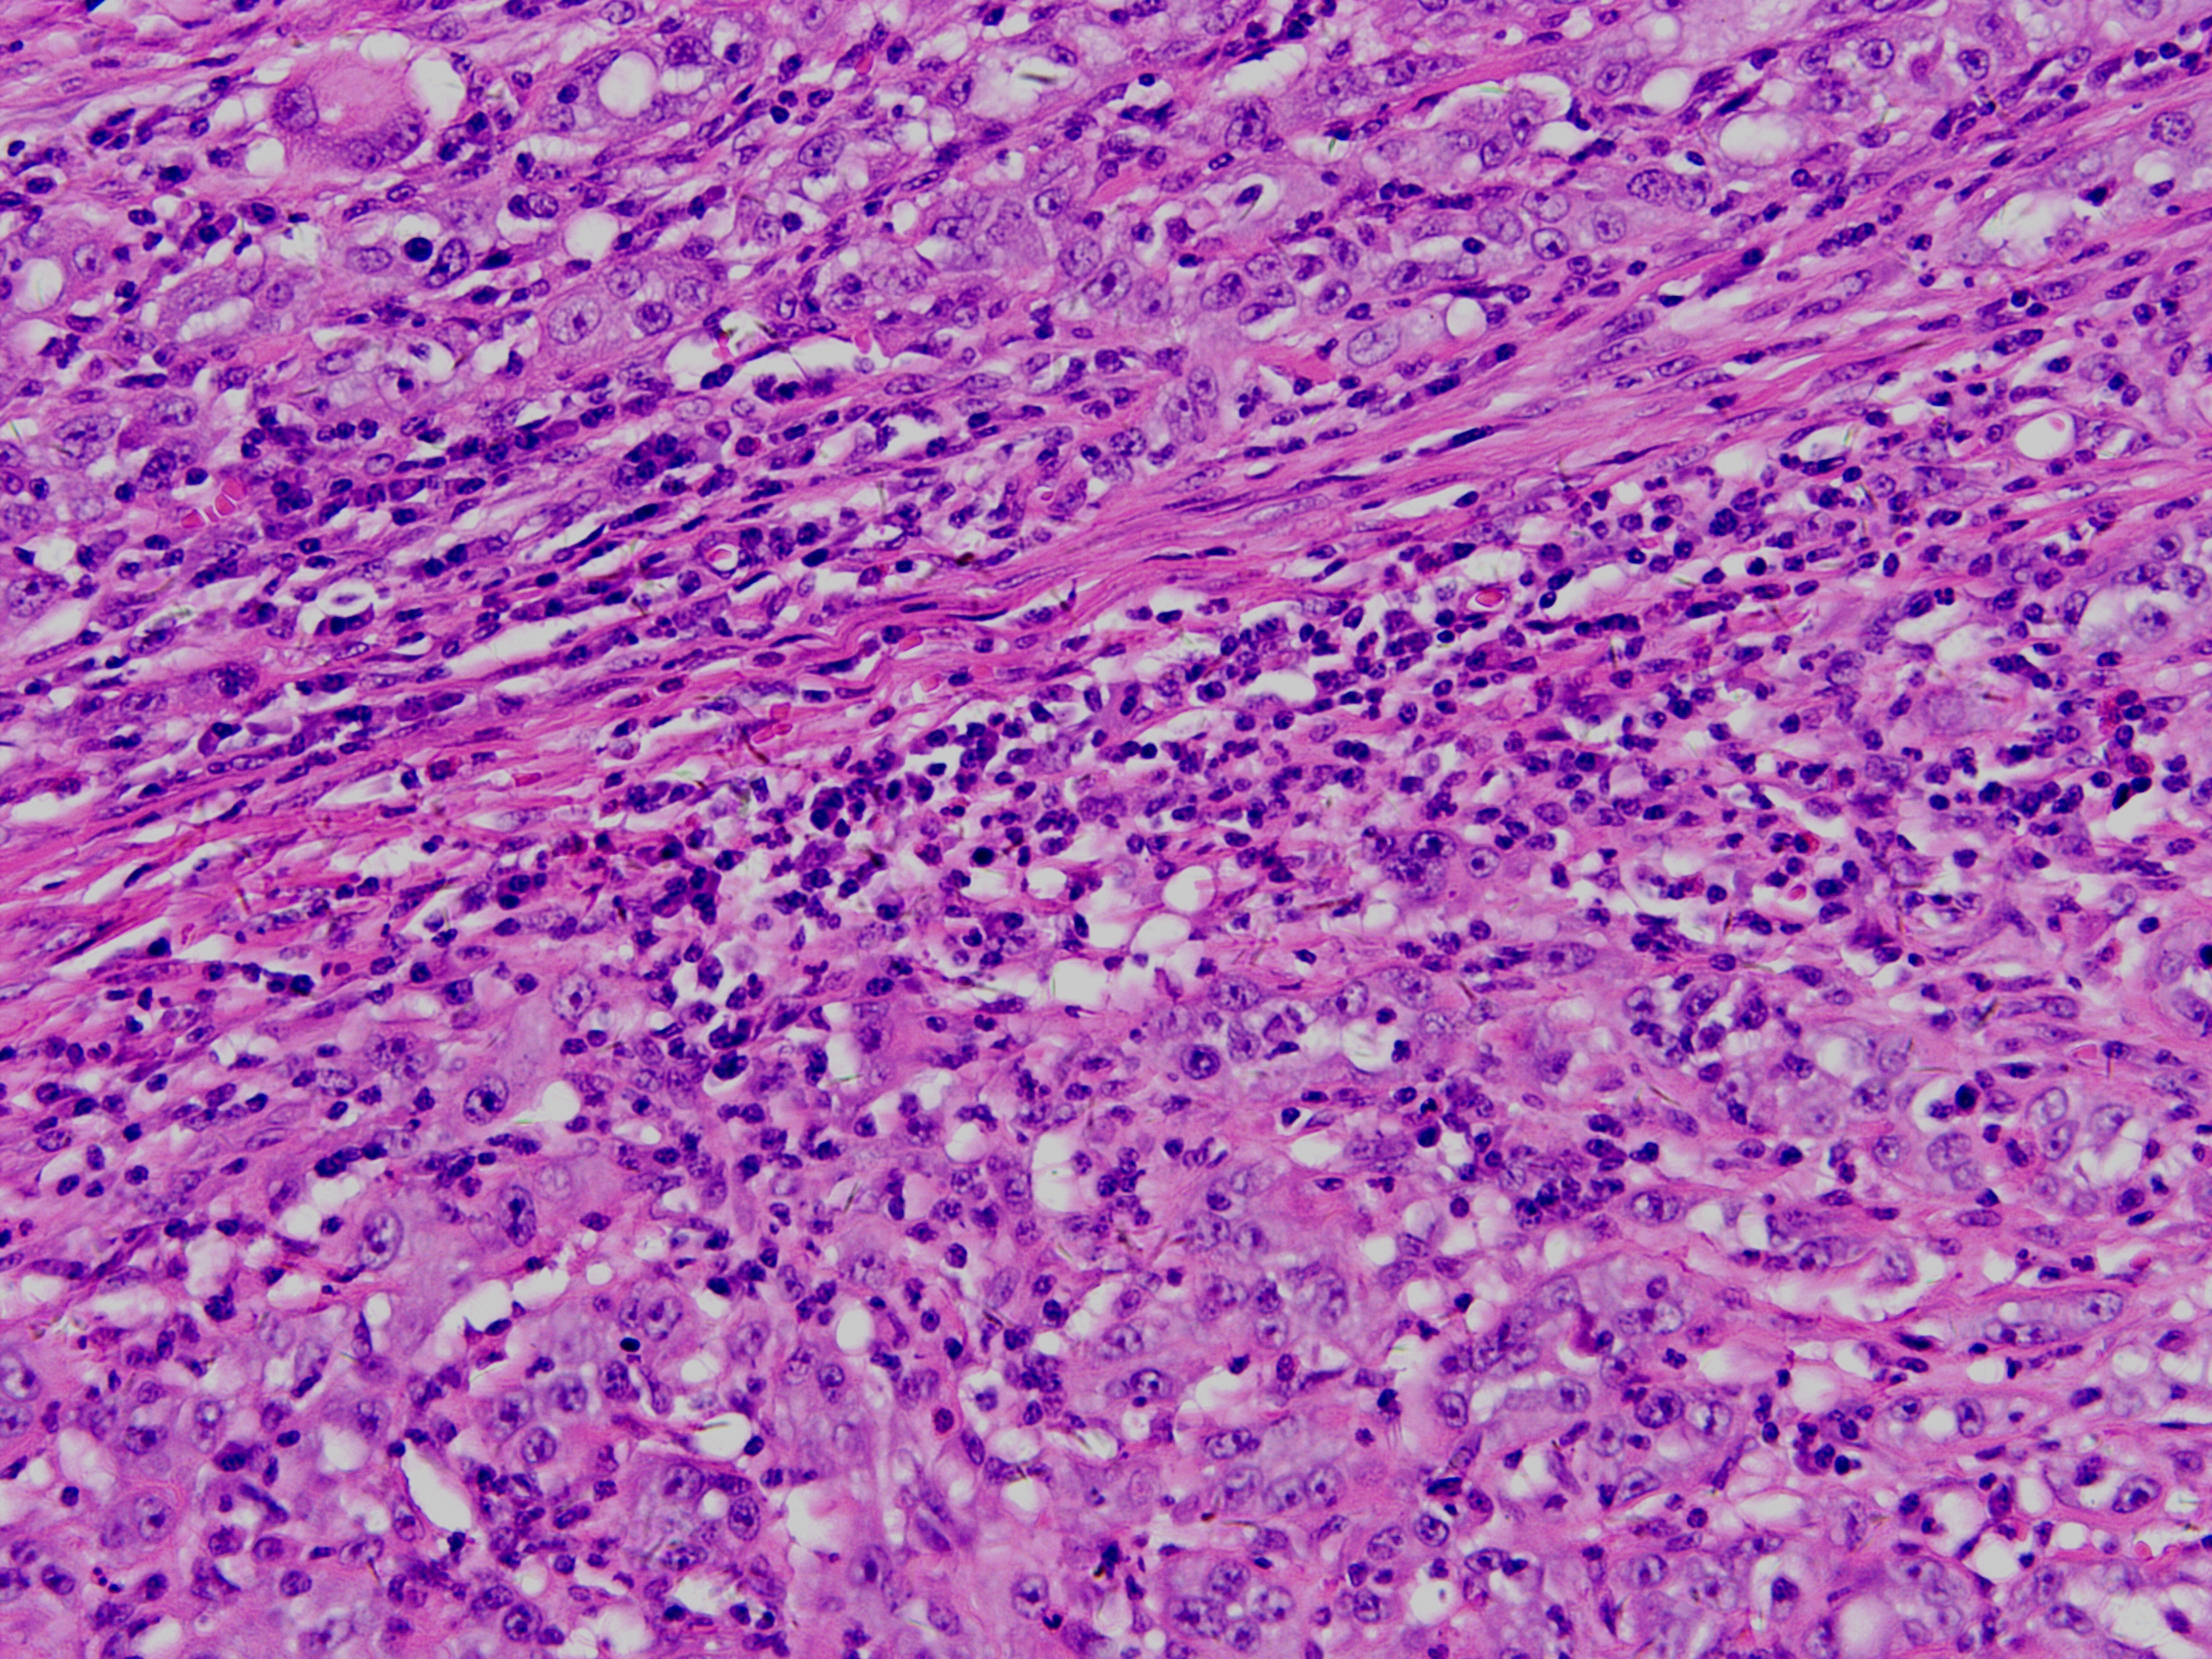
Above: original magnification ×200.
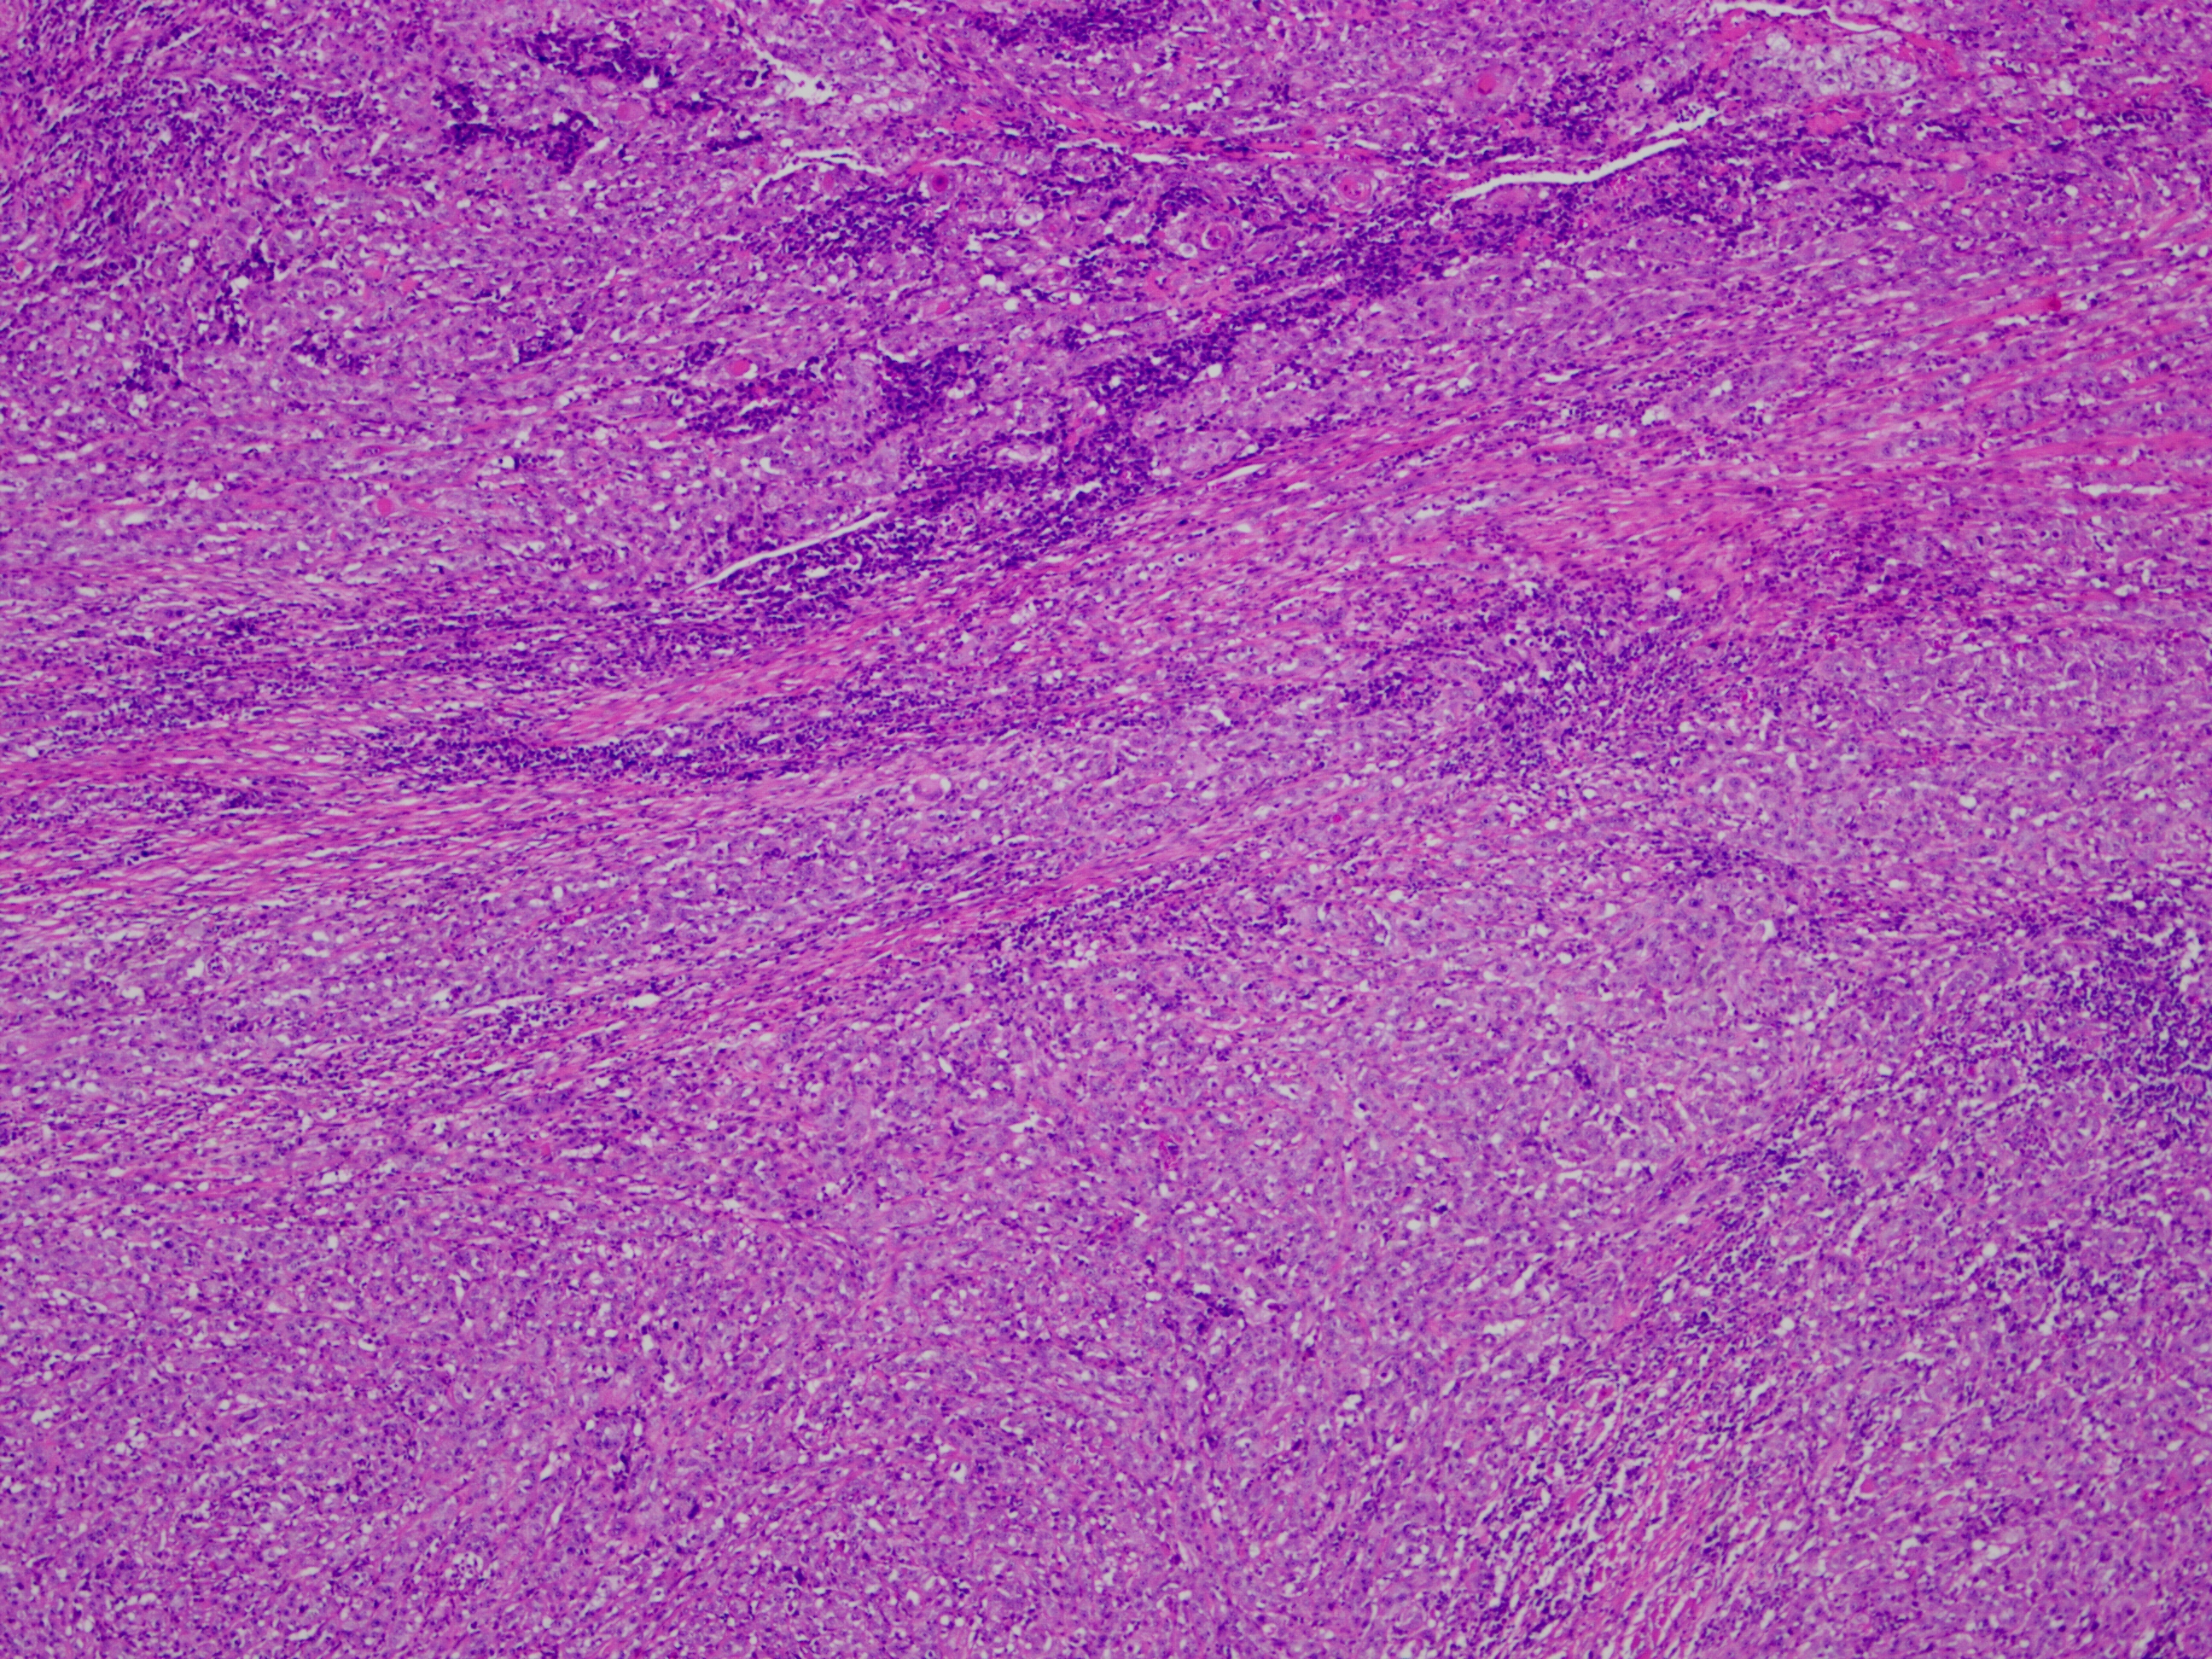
Above: original magnification ×40.
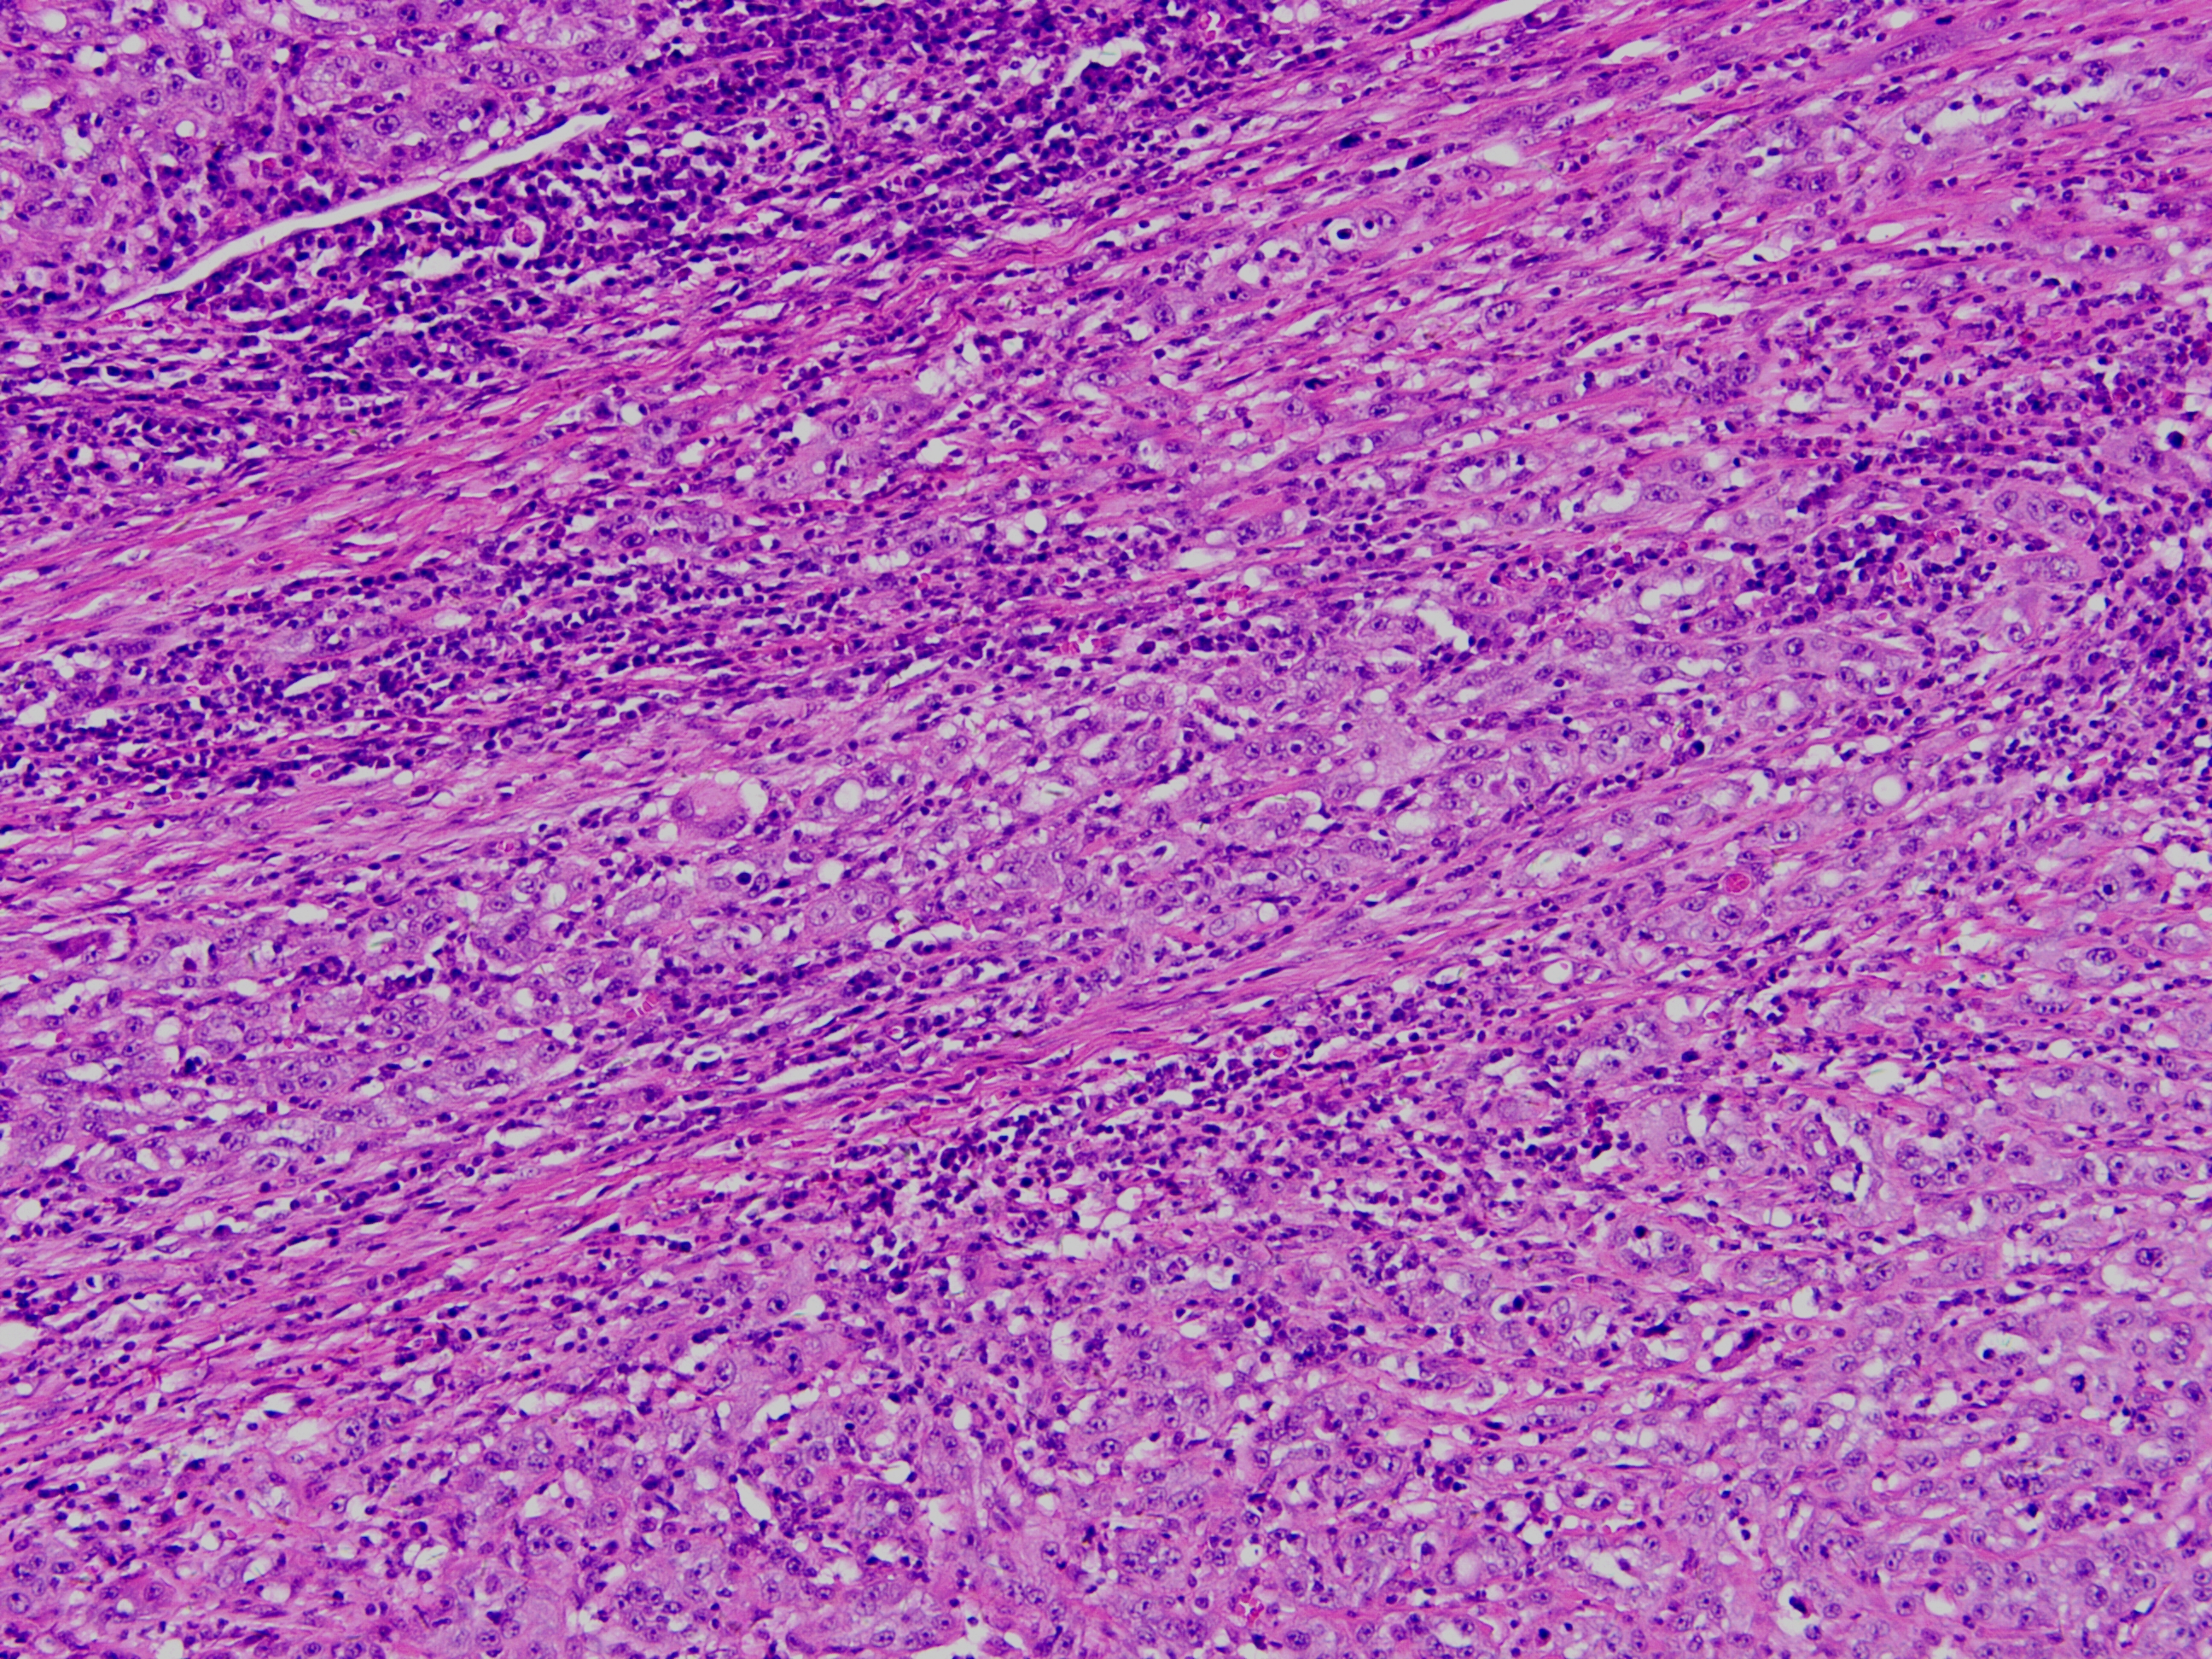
Above: original magnification ×100.
Formalin-fixed, paraffin-embedded tissue from the tongue, stained with H&E; three views of one area from the tumor core.
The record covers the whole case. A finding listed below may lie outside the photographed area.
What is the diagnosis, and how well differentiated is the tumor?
Poorly differentiated squamous cell carcinoma of the tongue.
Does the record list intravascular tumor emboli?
No.
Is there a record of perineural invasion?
Yes, this was recorded.
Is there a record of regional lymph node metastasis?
Yes, this was recorded.
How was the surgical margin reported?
Negative.